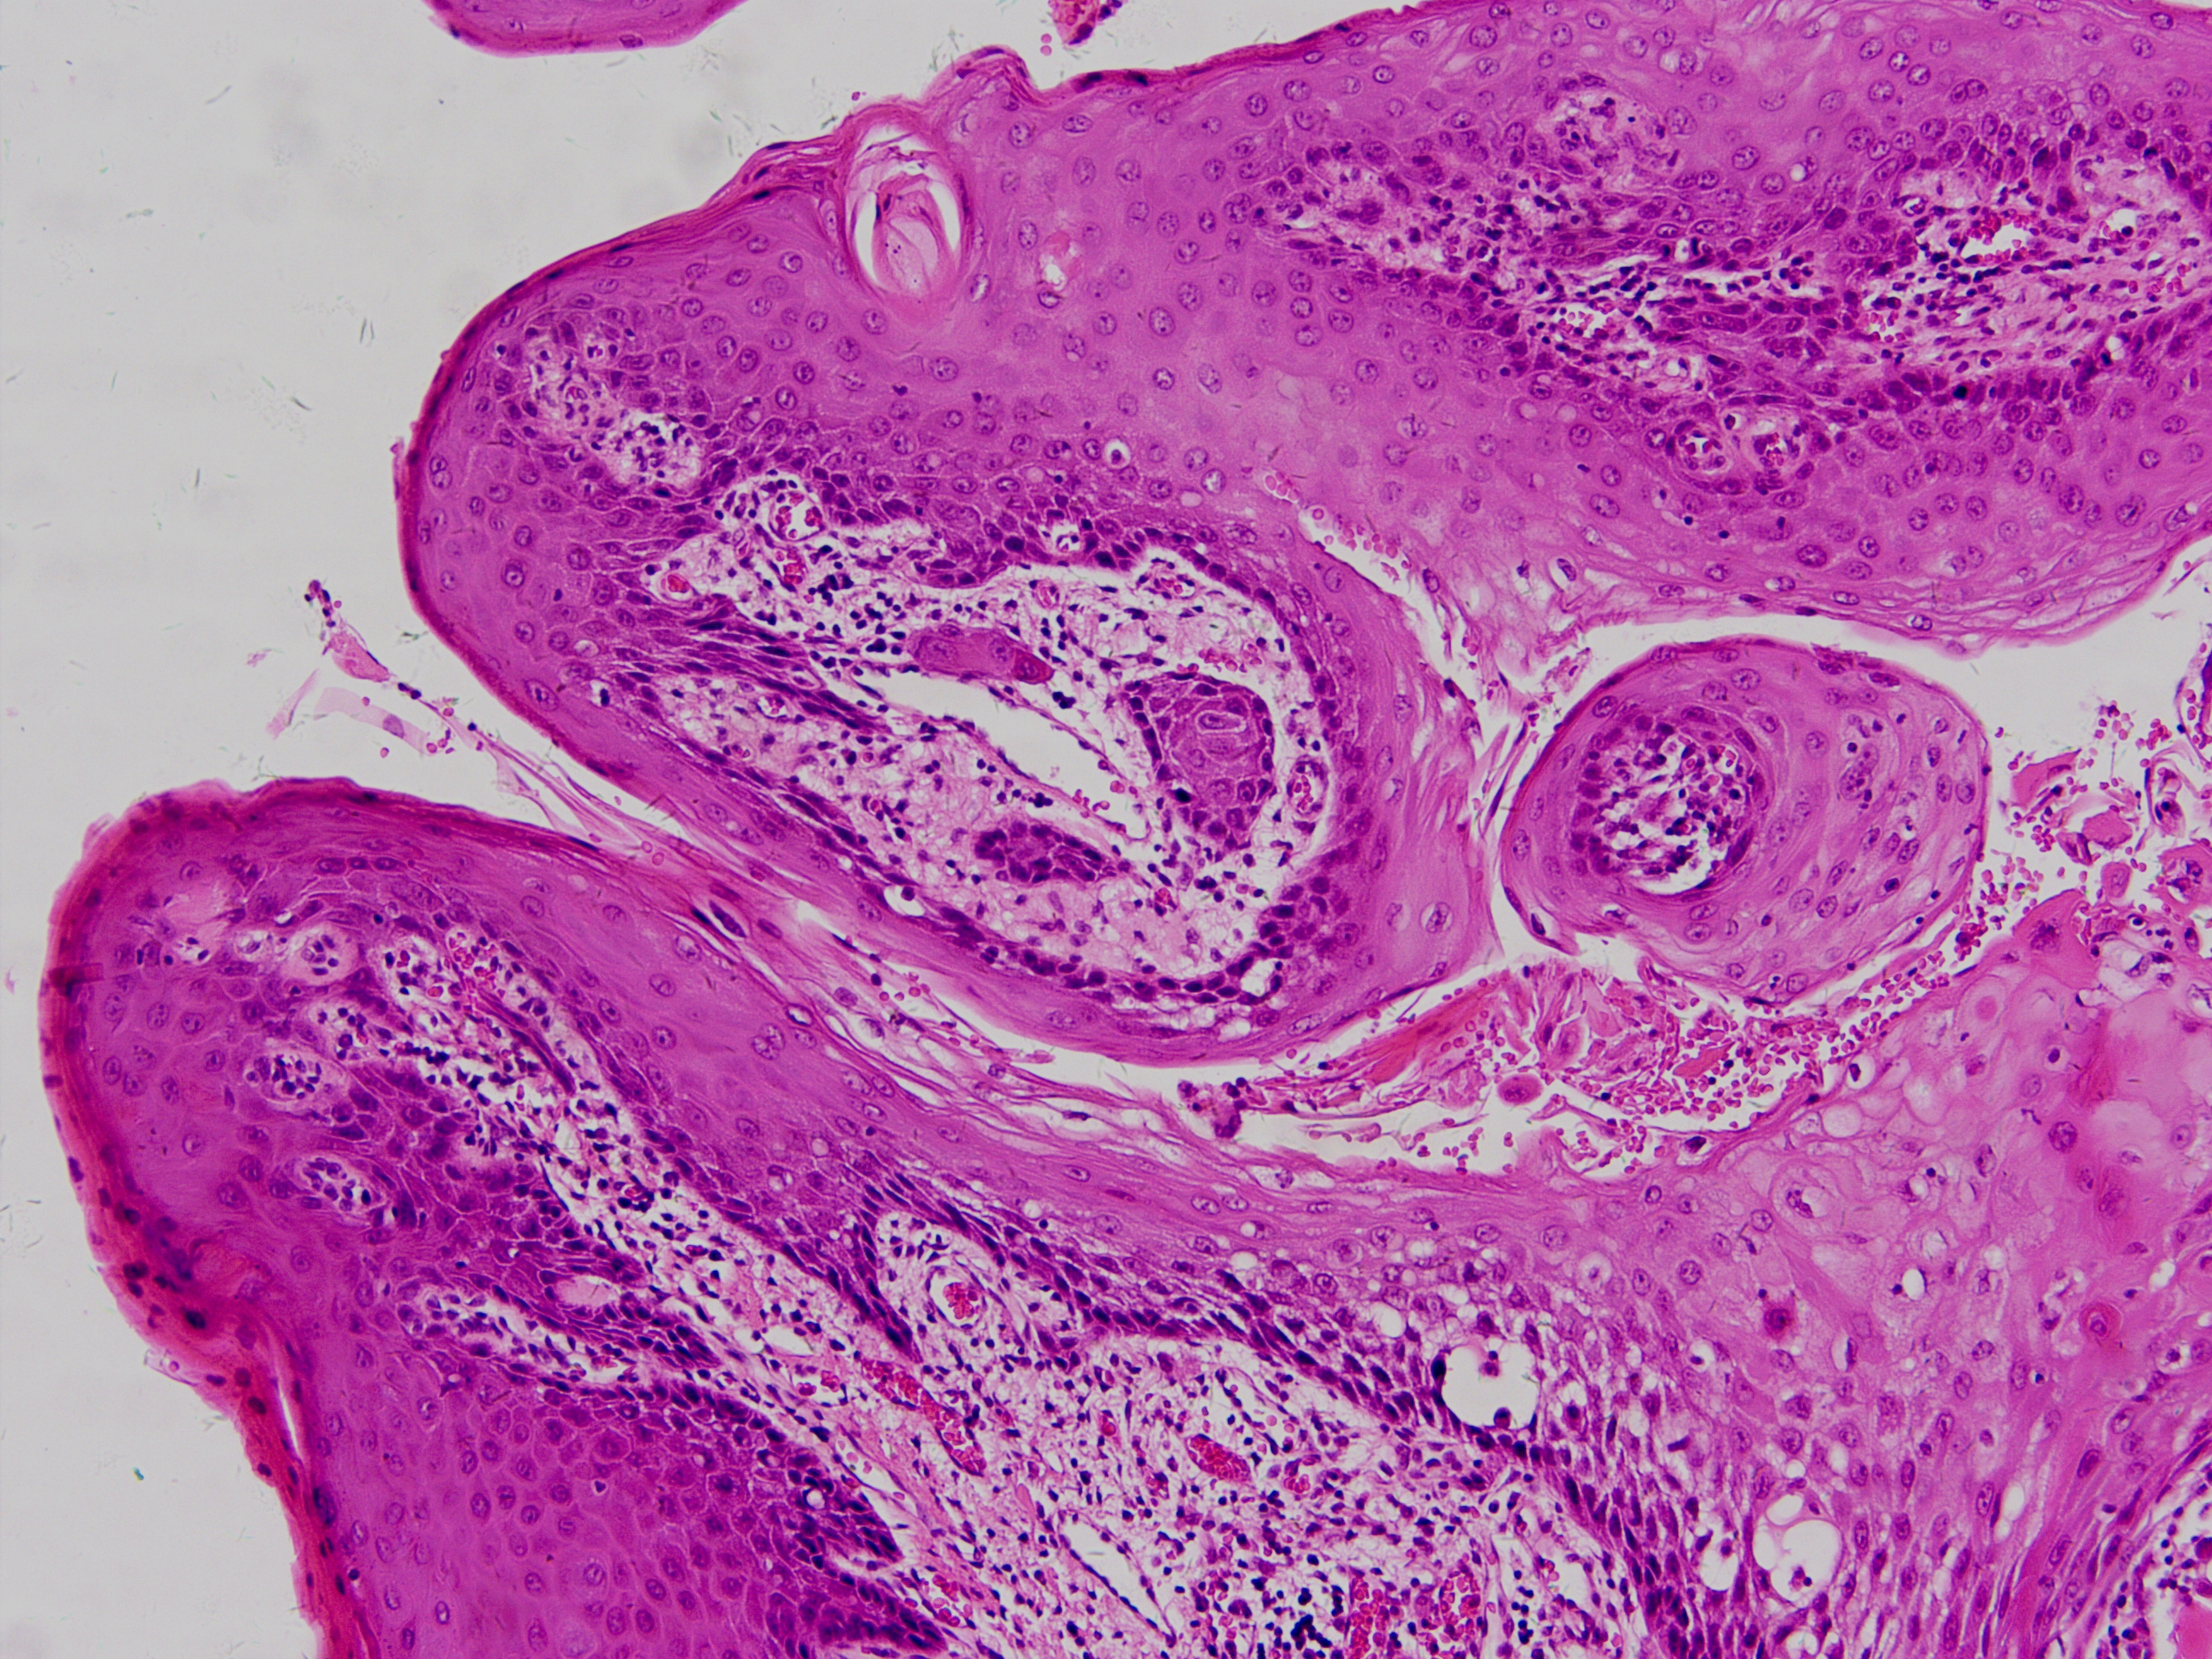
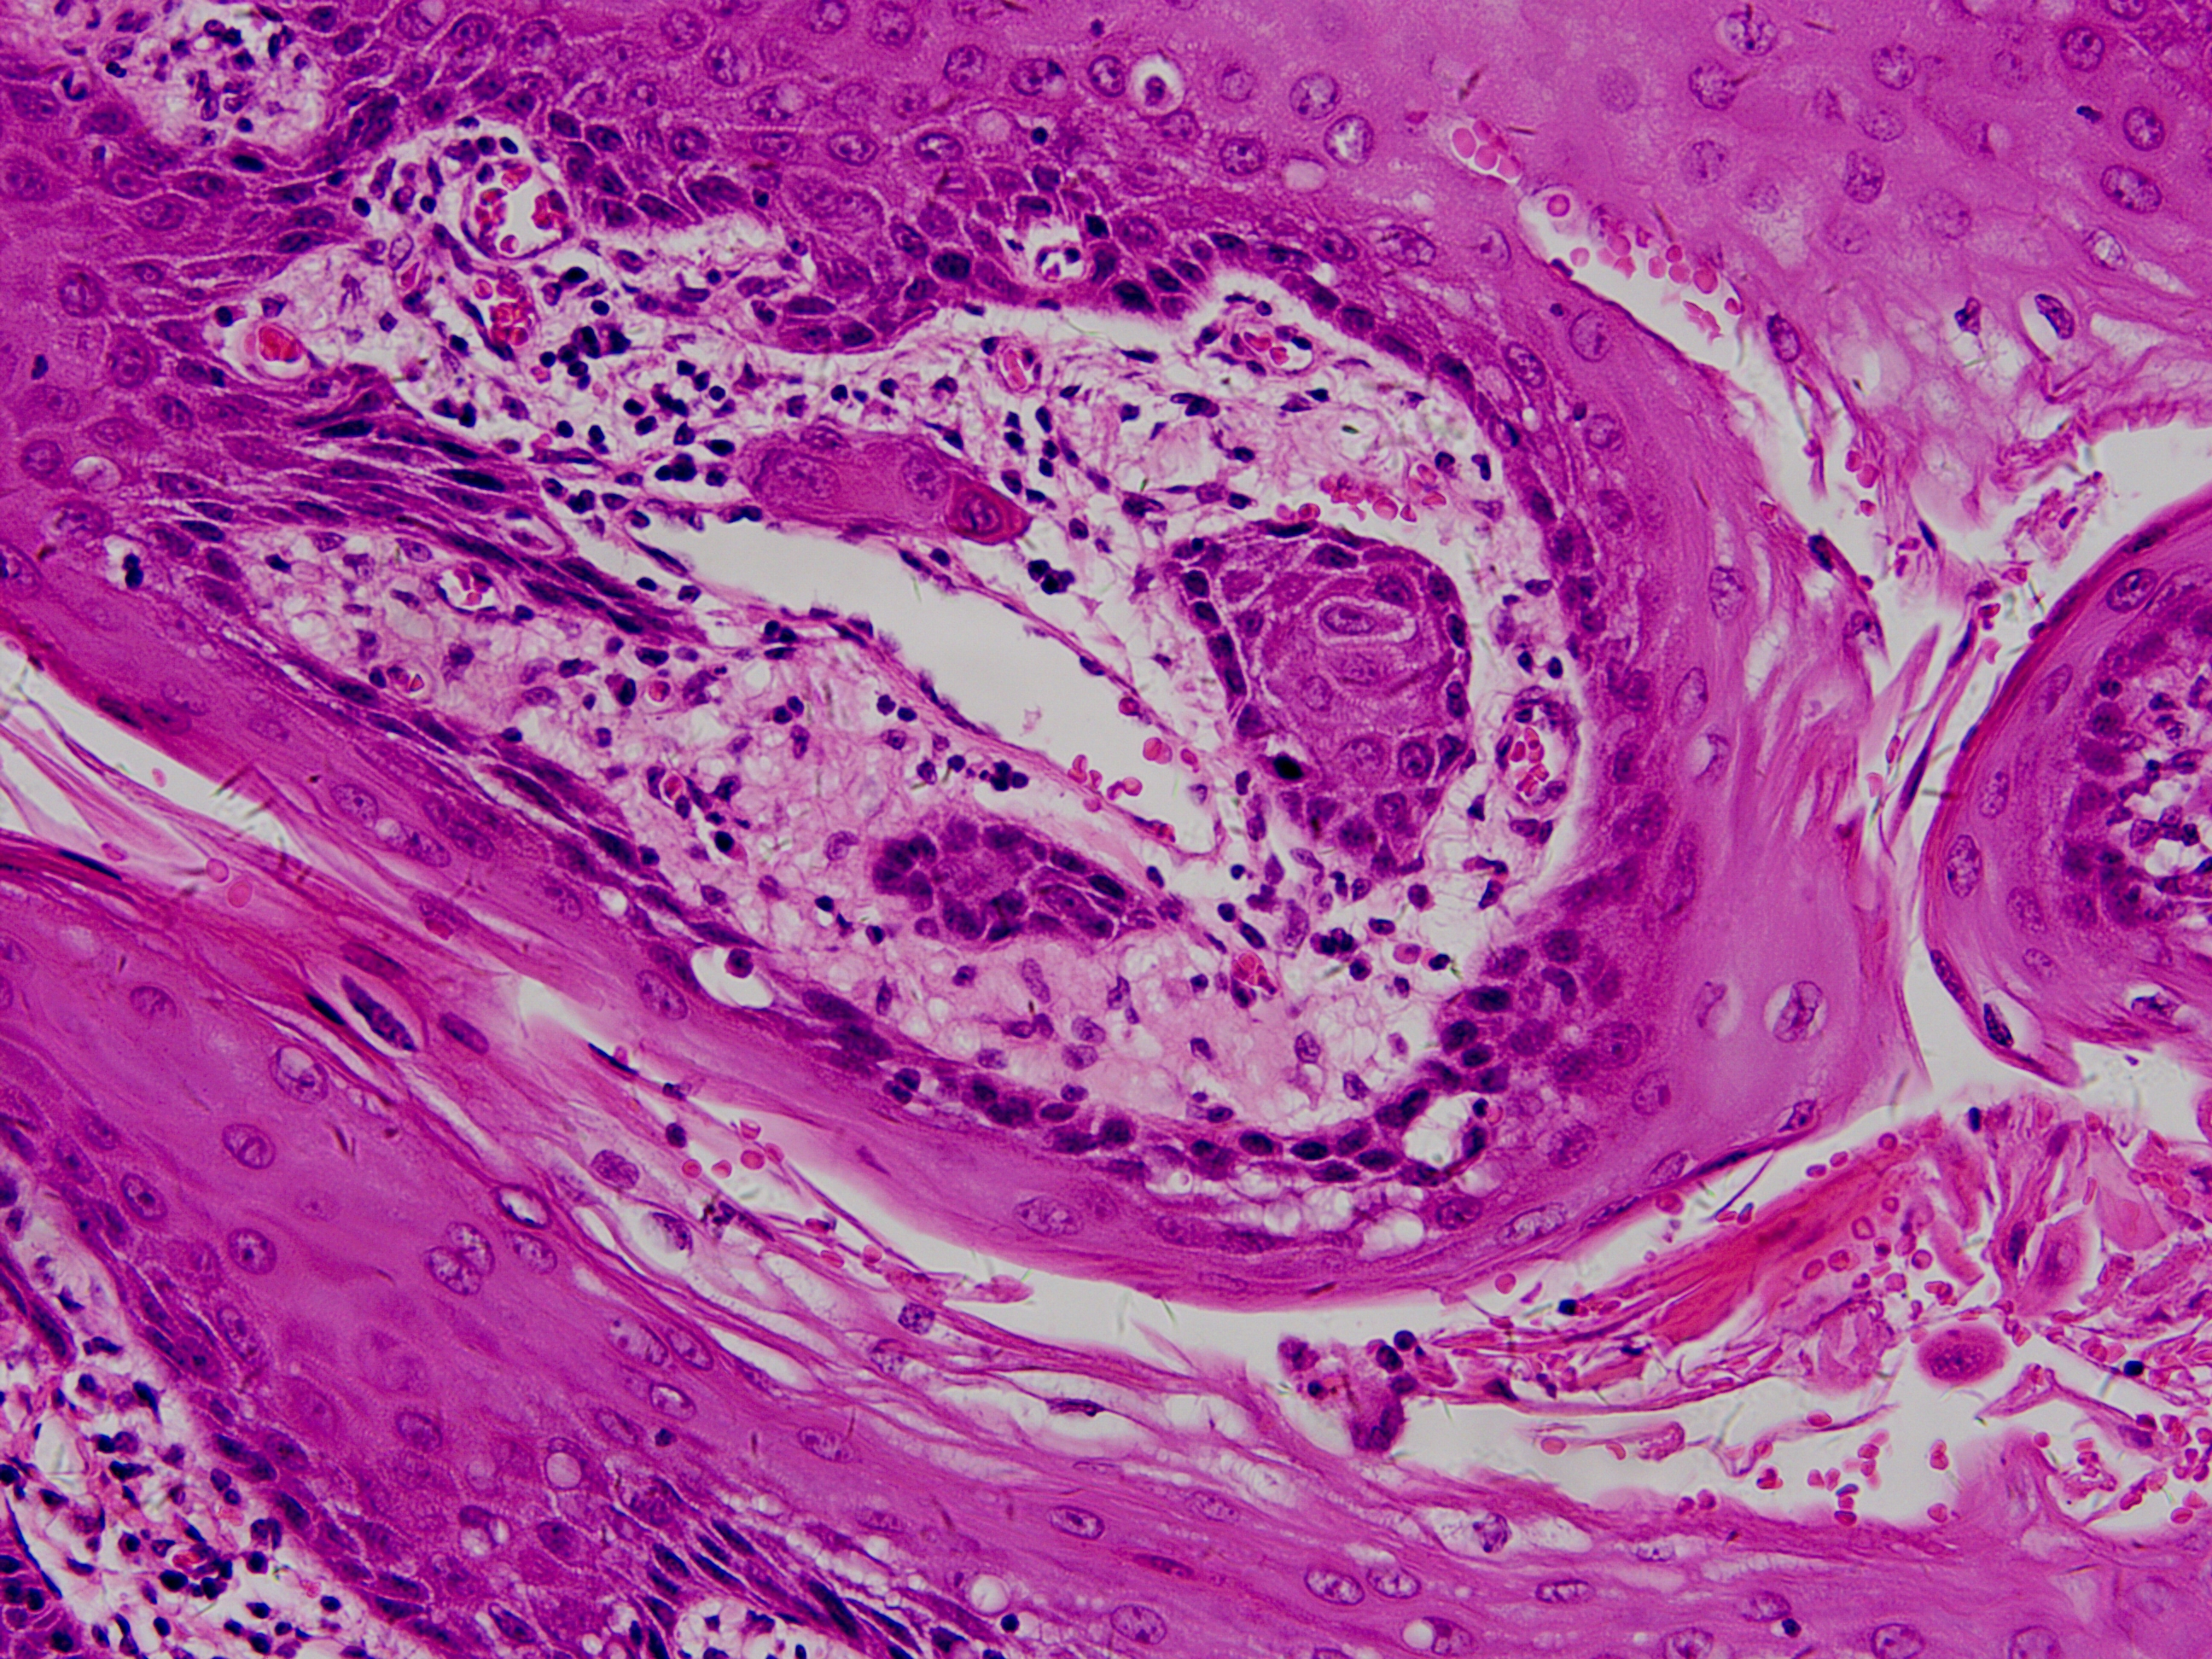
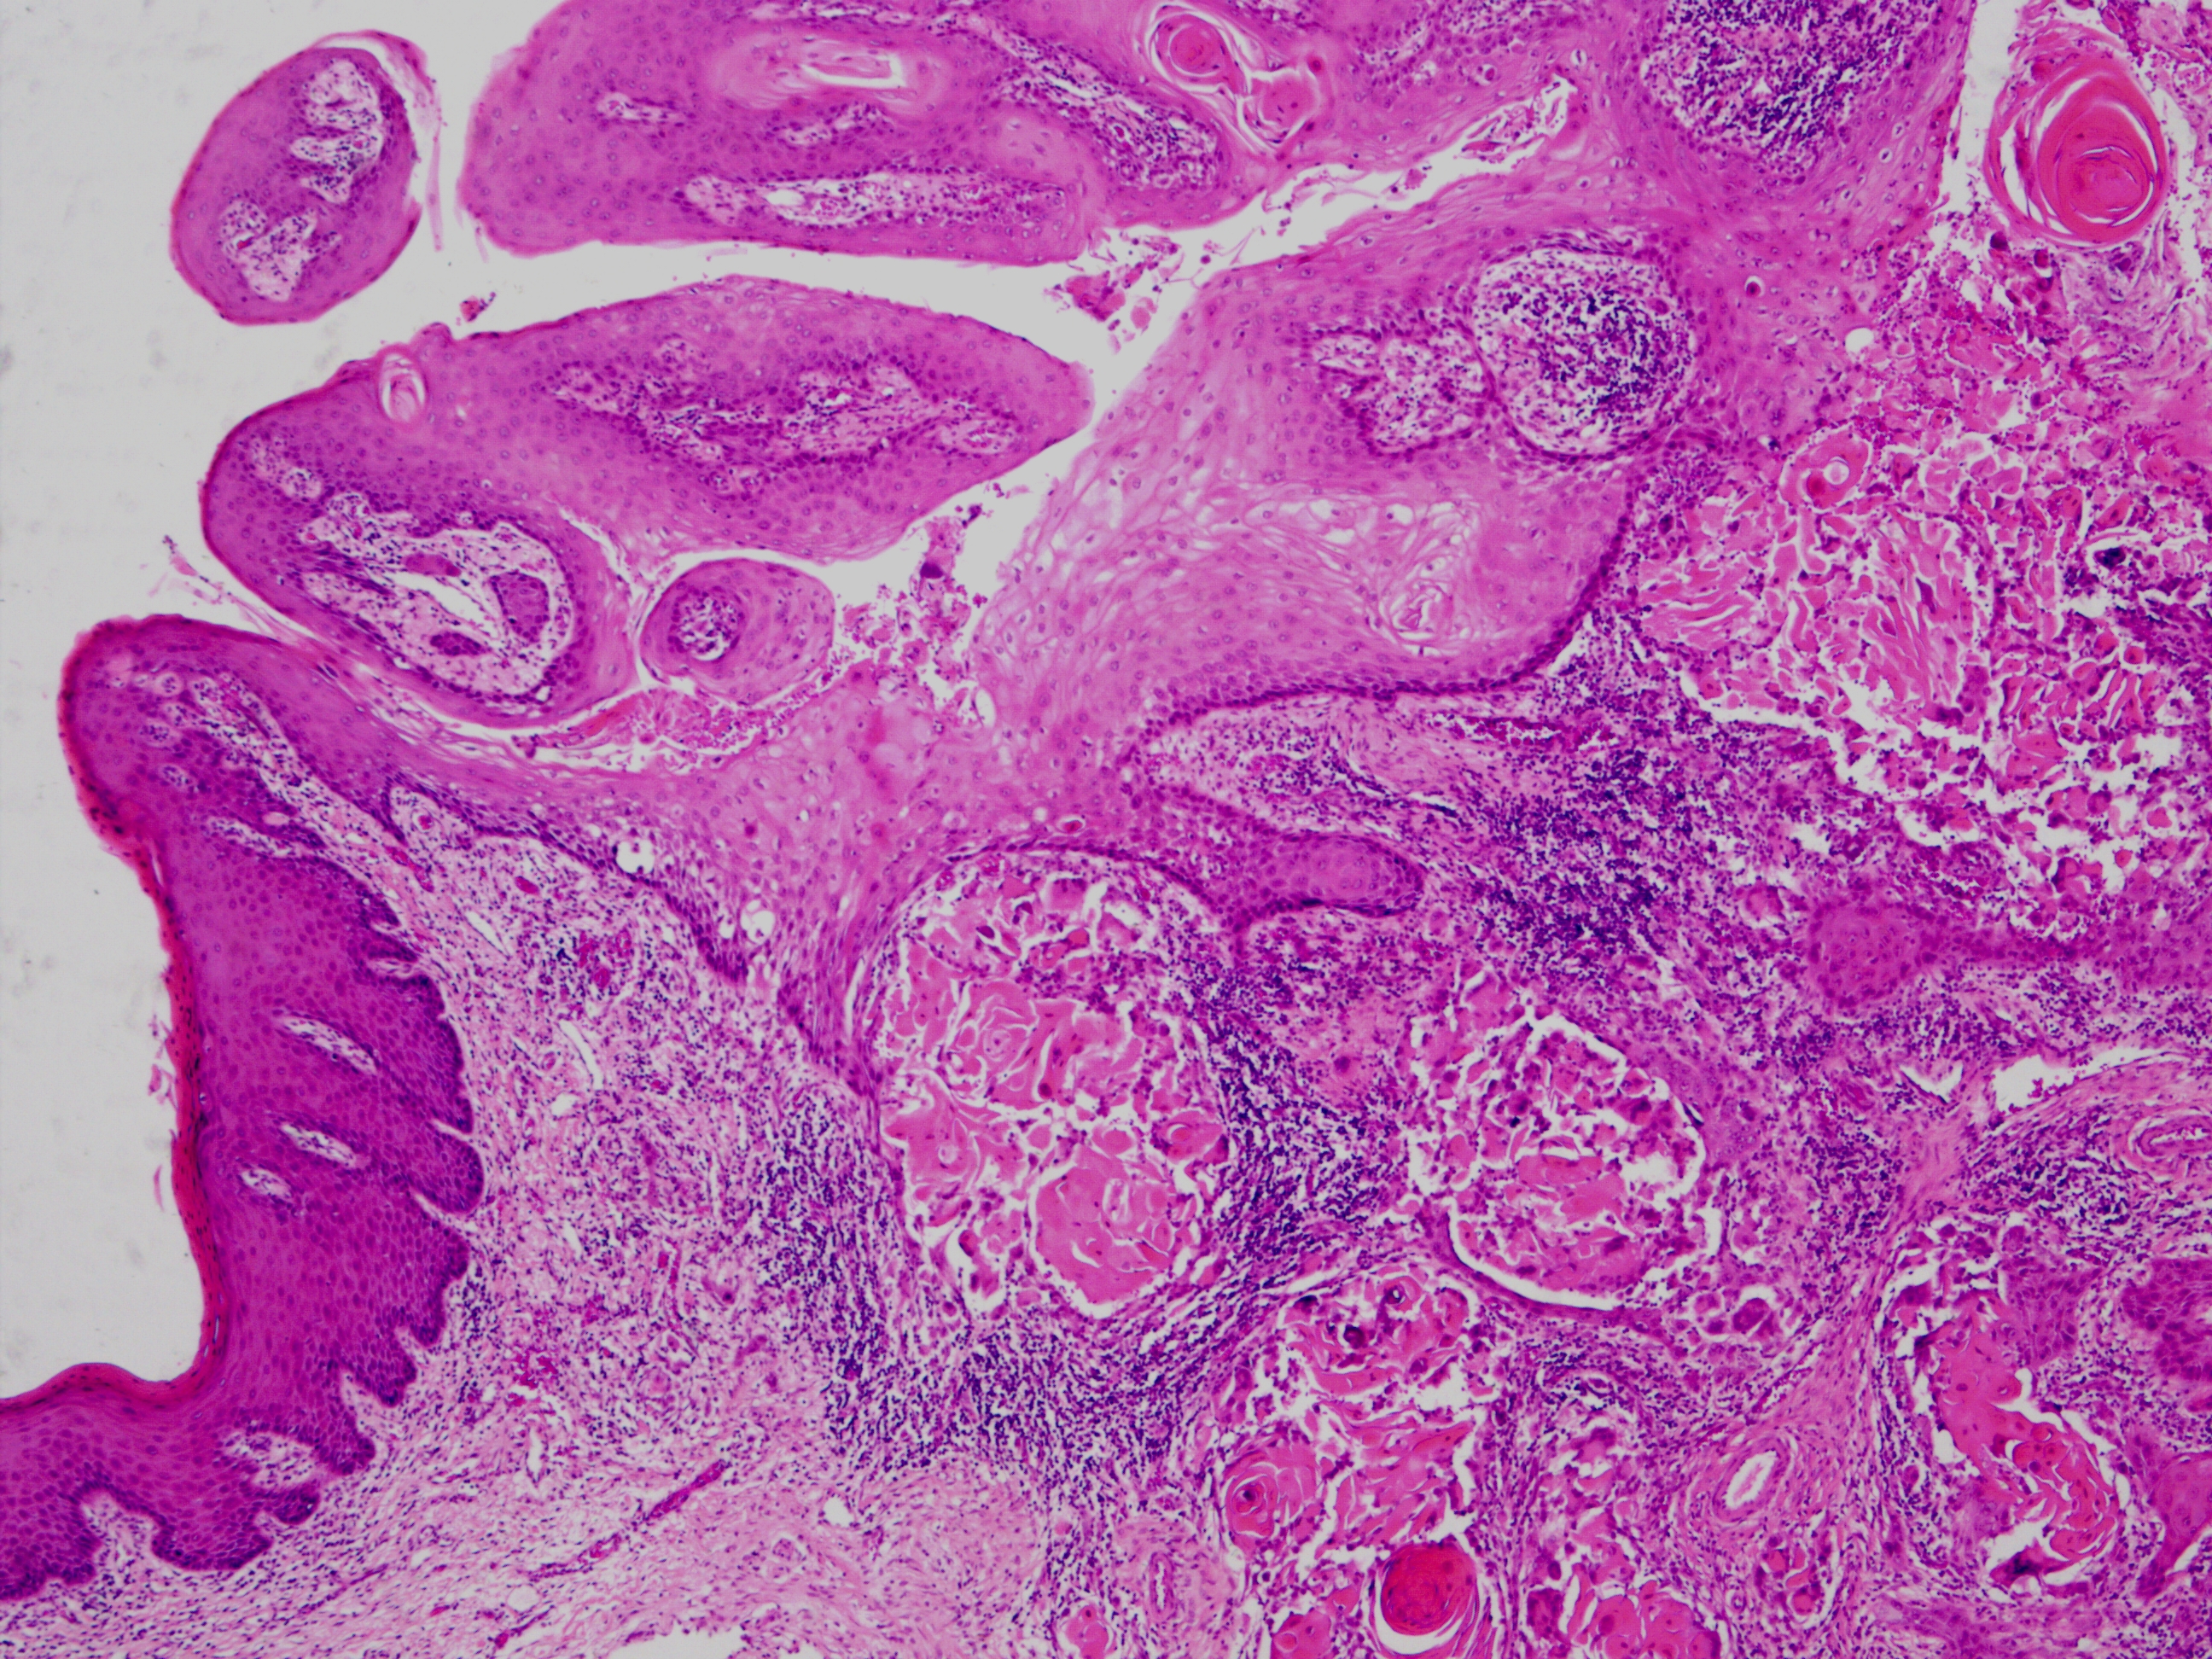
H&E-stained tissue from a patient who had surgery for a lesion of the inner cheek. The photos show the lesion at ×100, ×200 and ×40, in that order.
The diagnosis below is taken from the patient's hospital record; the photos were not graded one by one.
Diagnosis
Well differentiated squamous cell carcinoma (G1).